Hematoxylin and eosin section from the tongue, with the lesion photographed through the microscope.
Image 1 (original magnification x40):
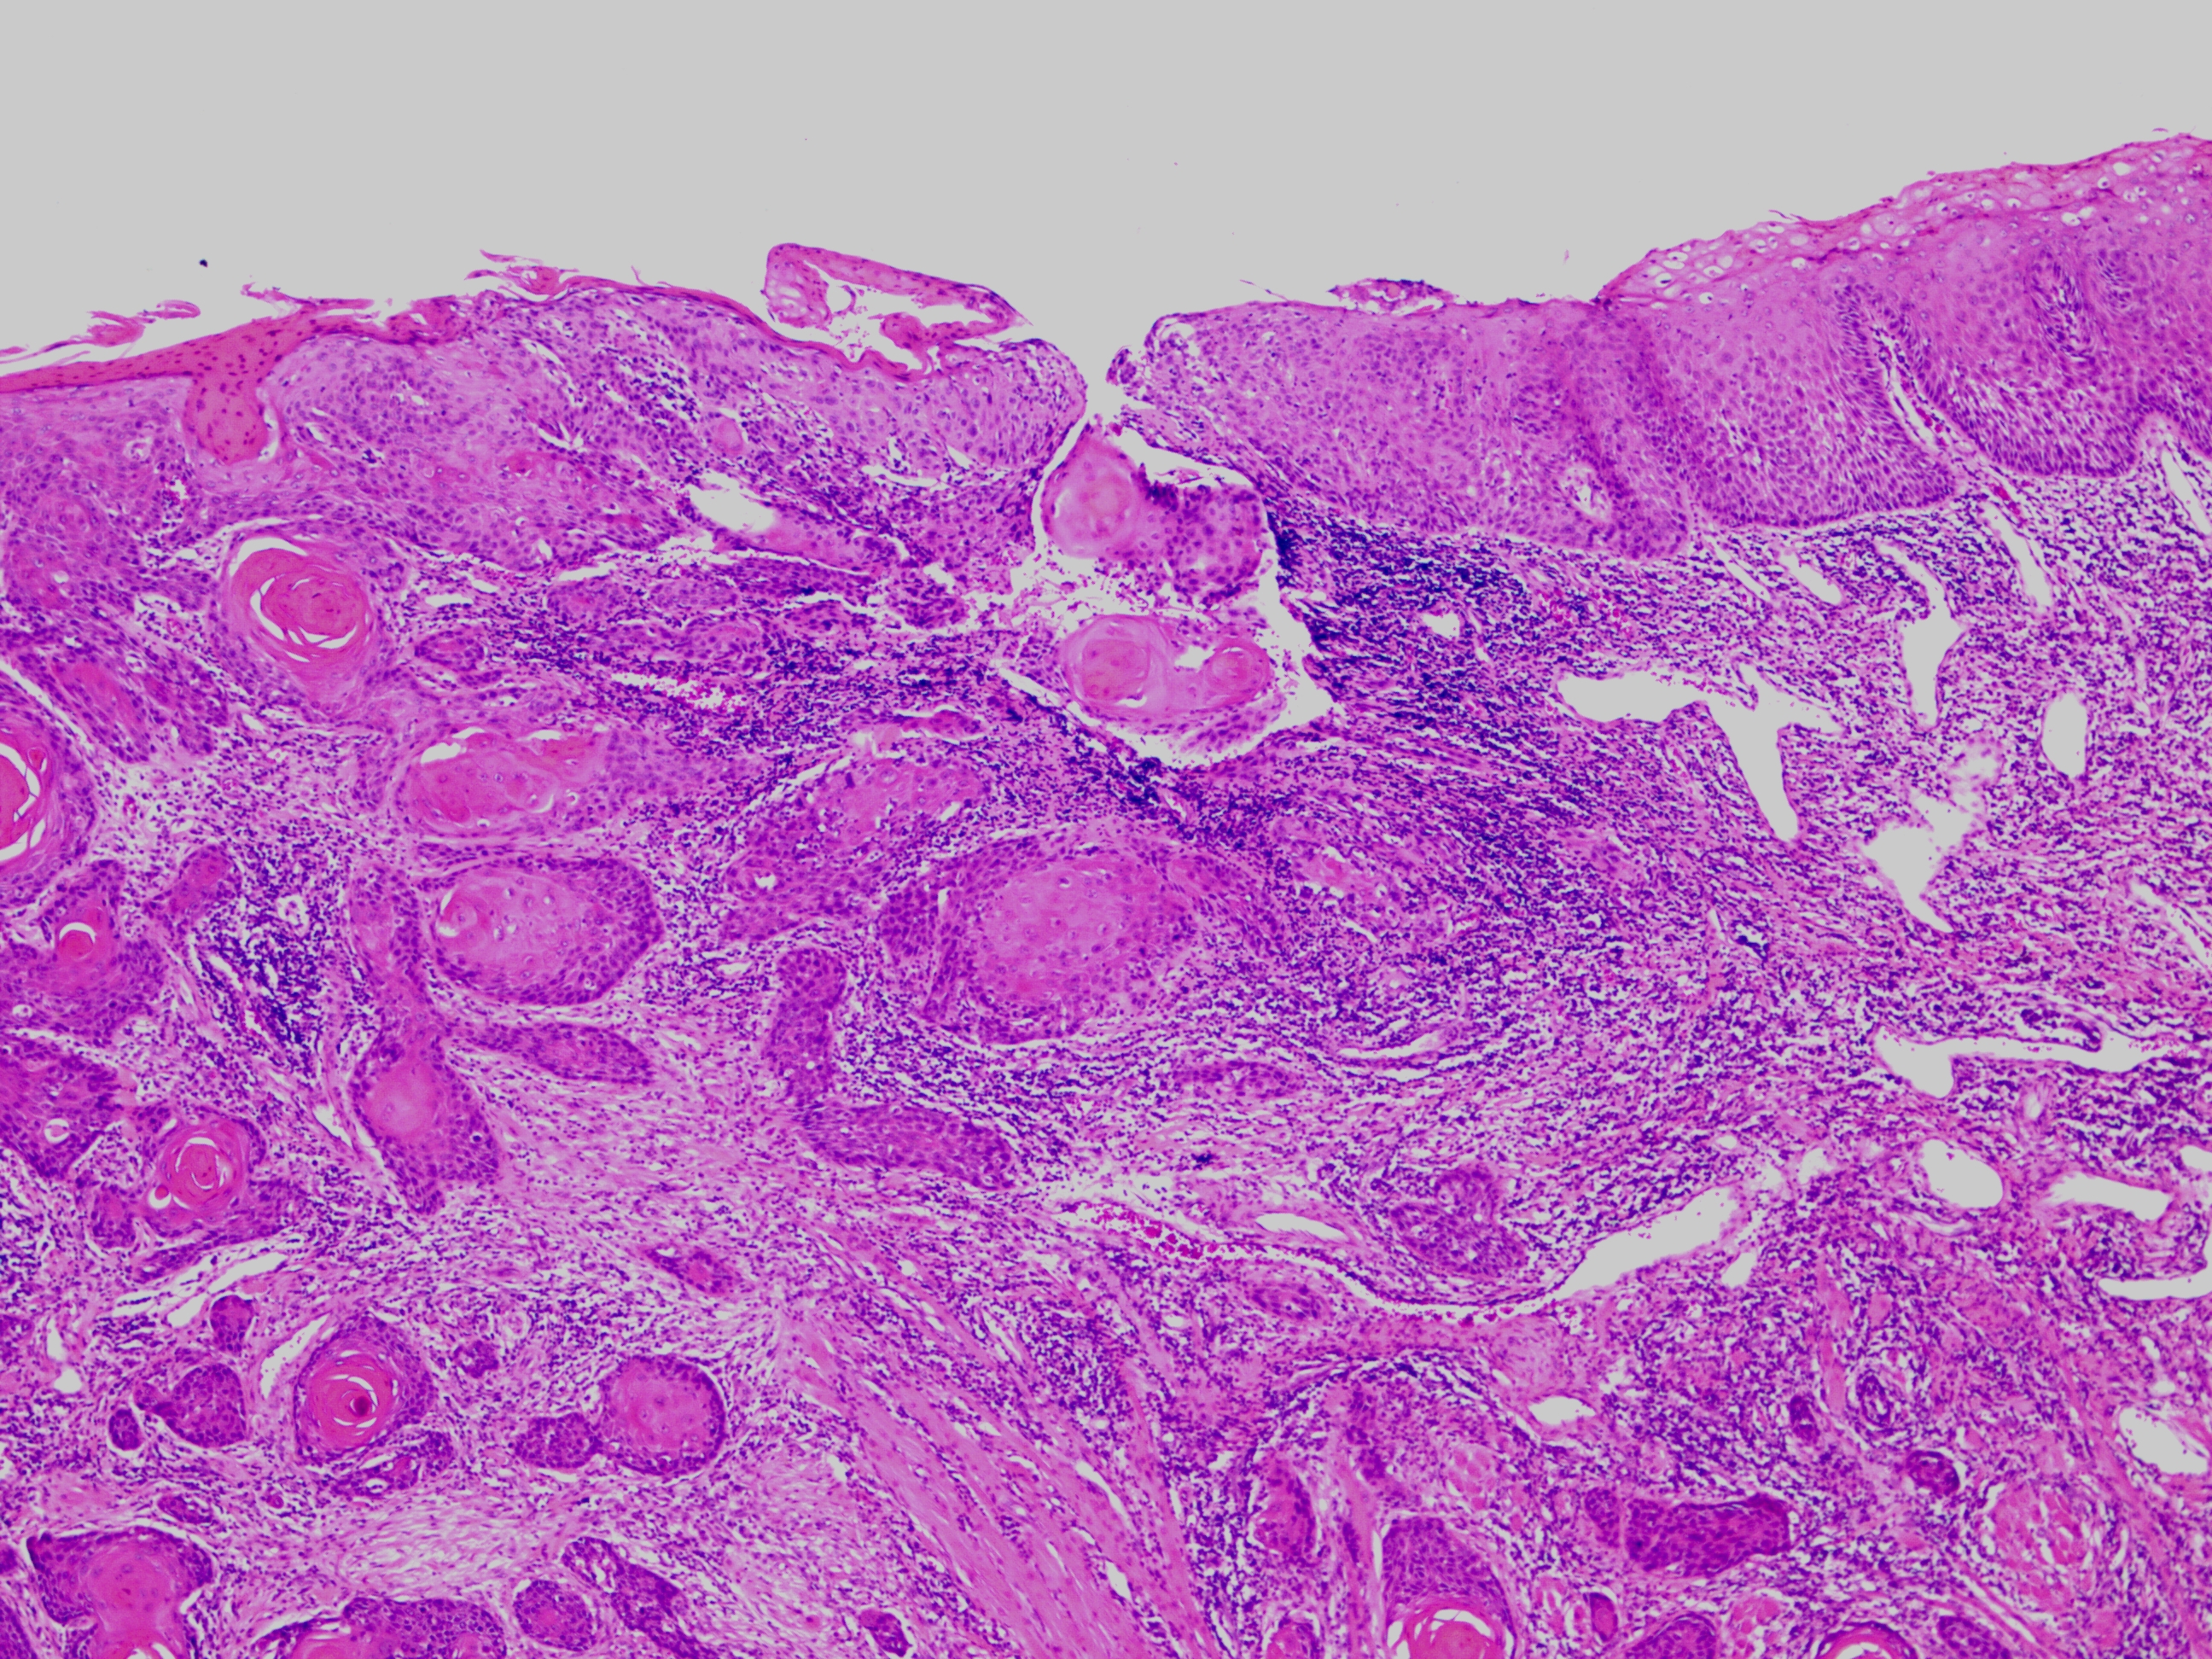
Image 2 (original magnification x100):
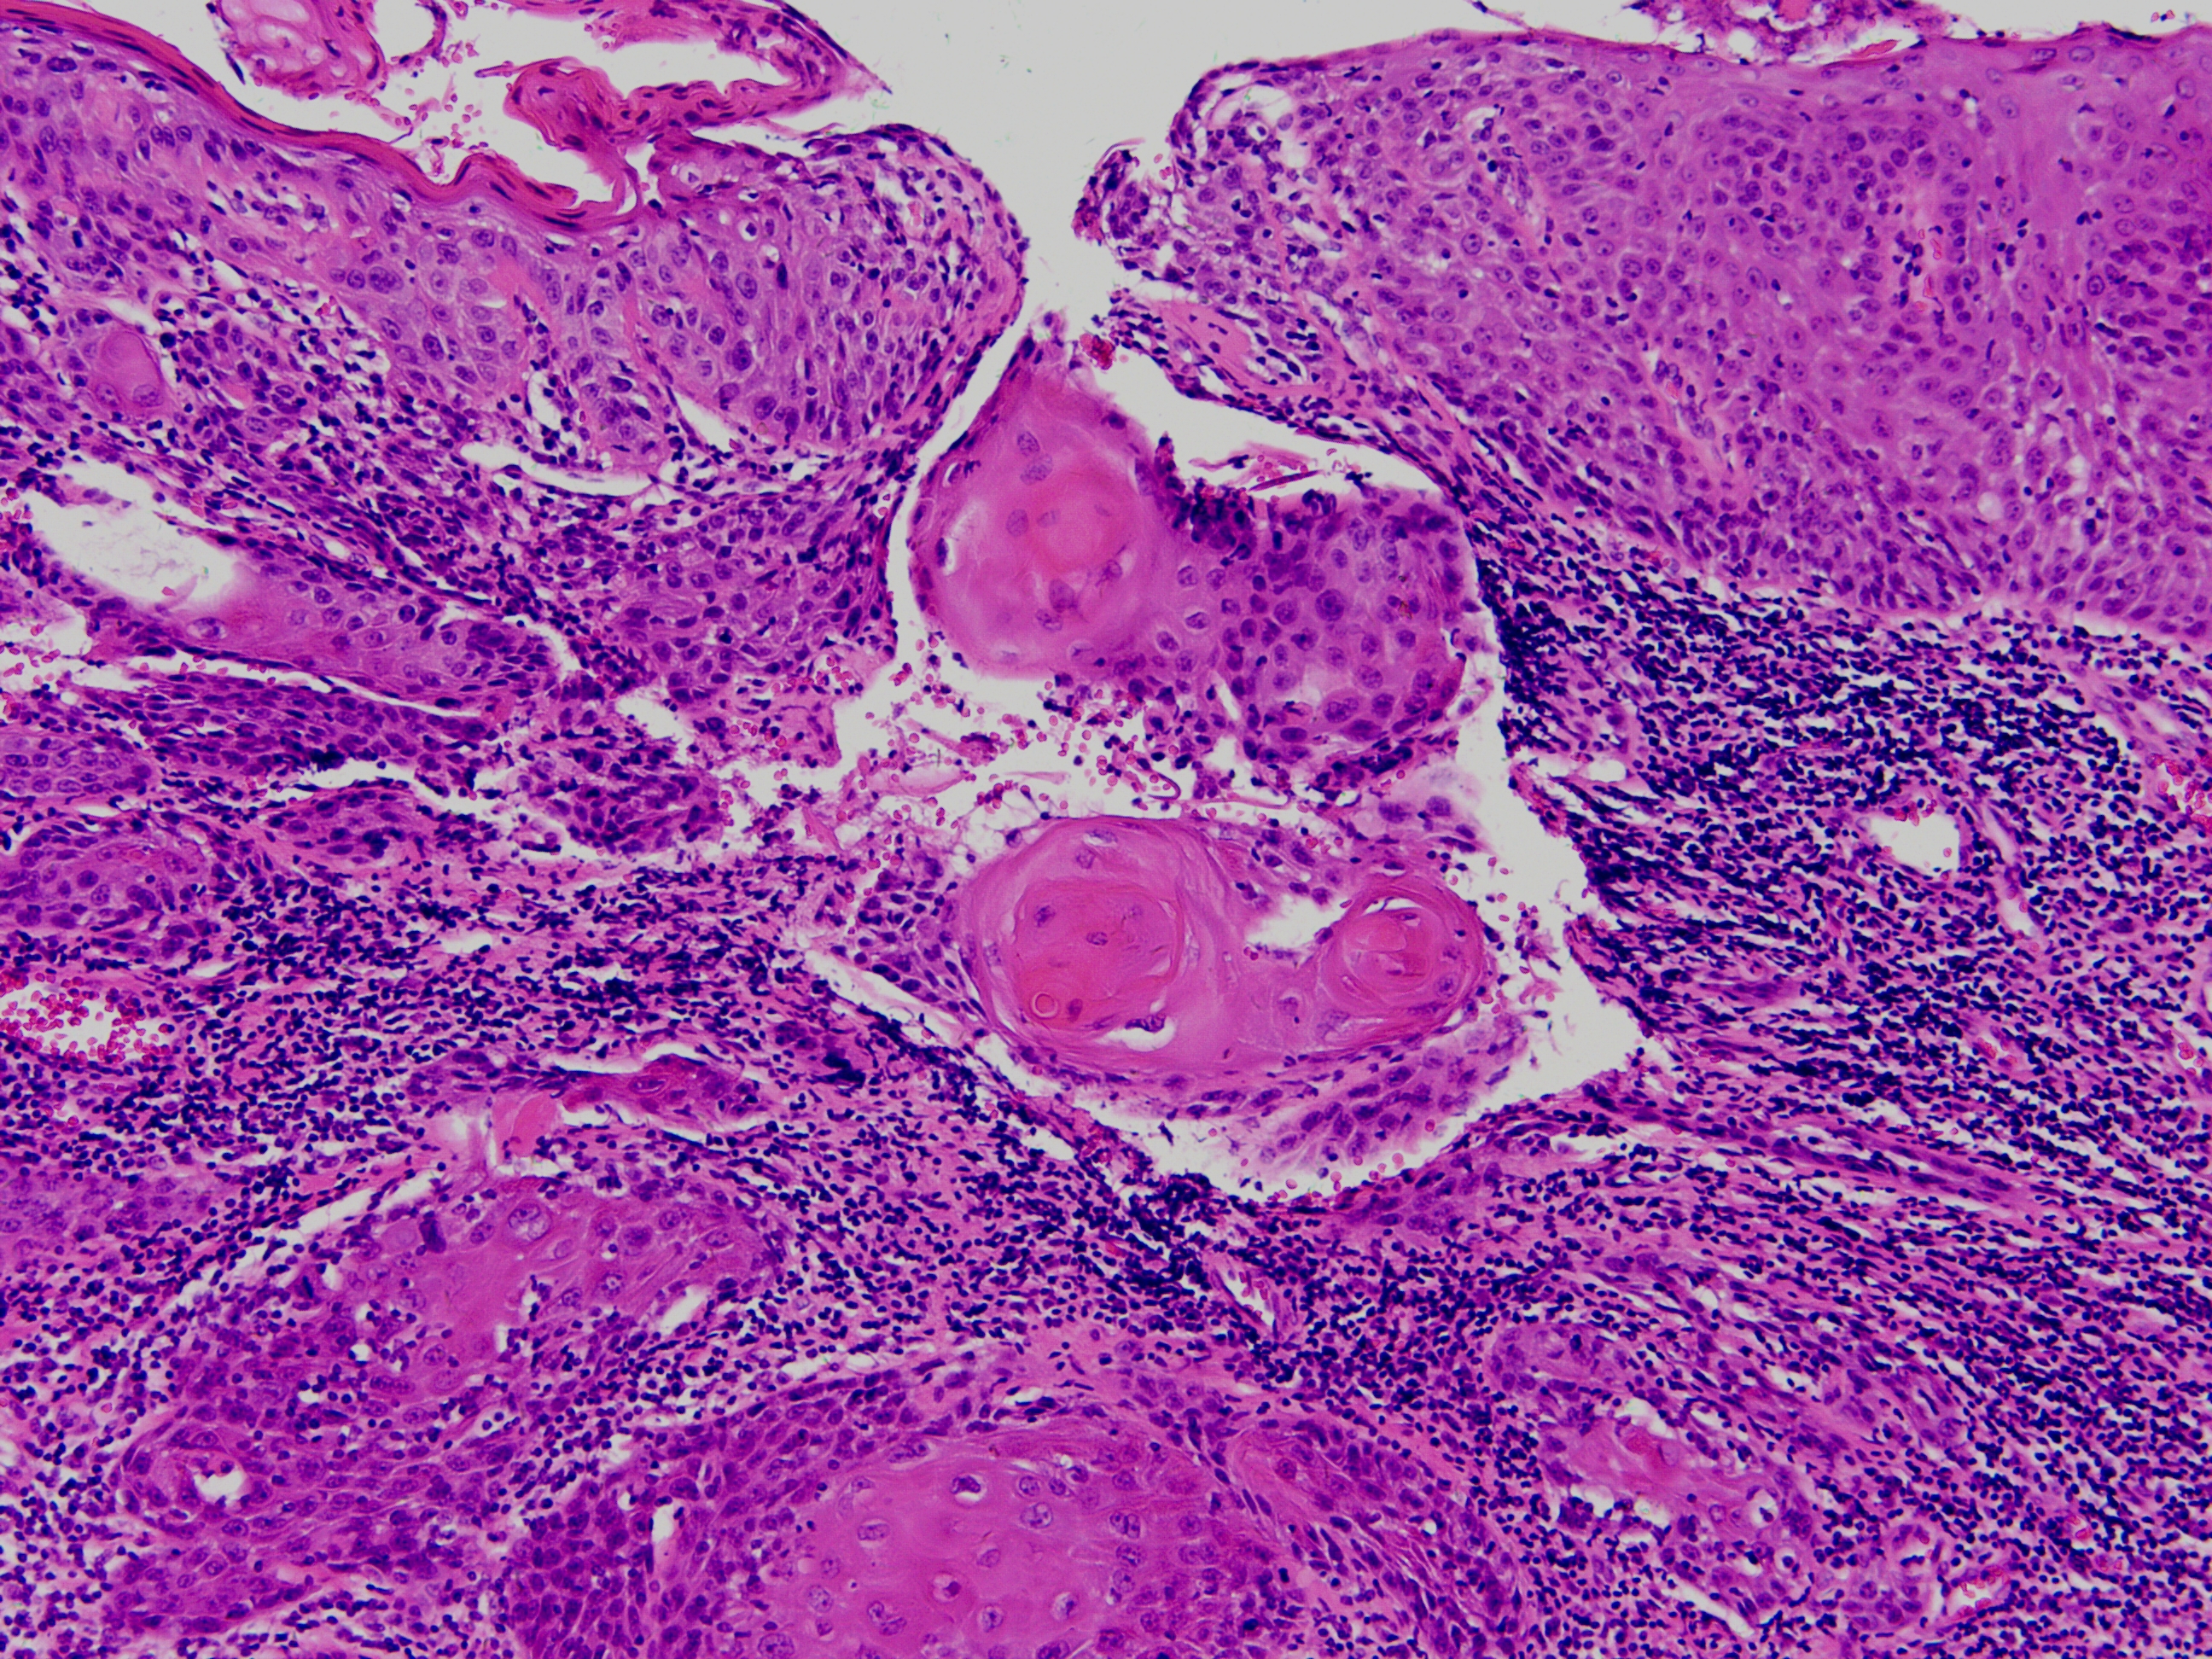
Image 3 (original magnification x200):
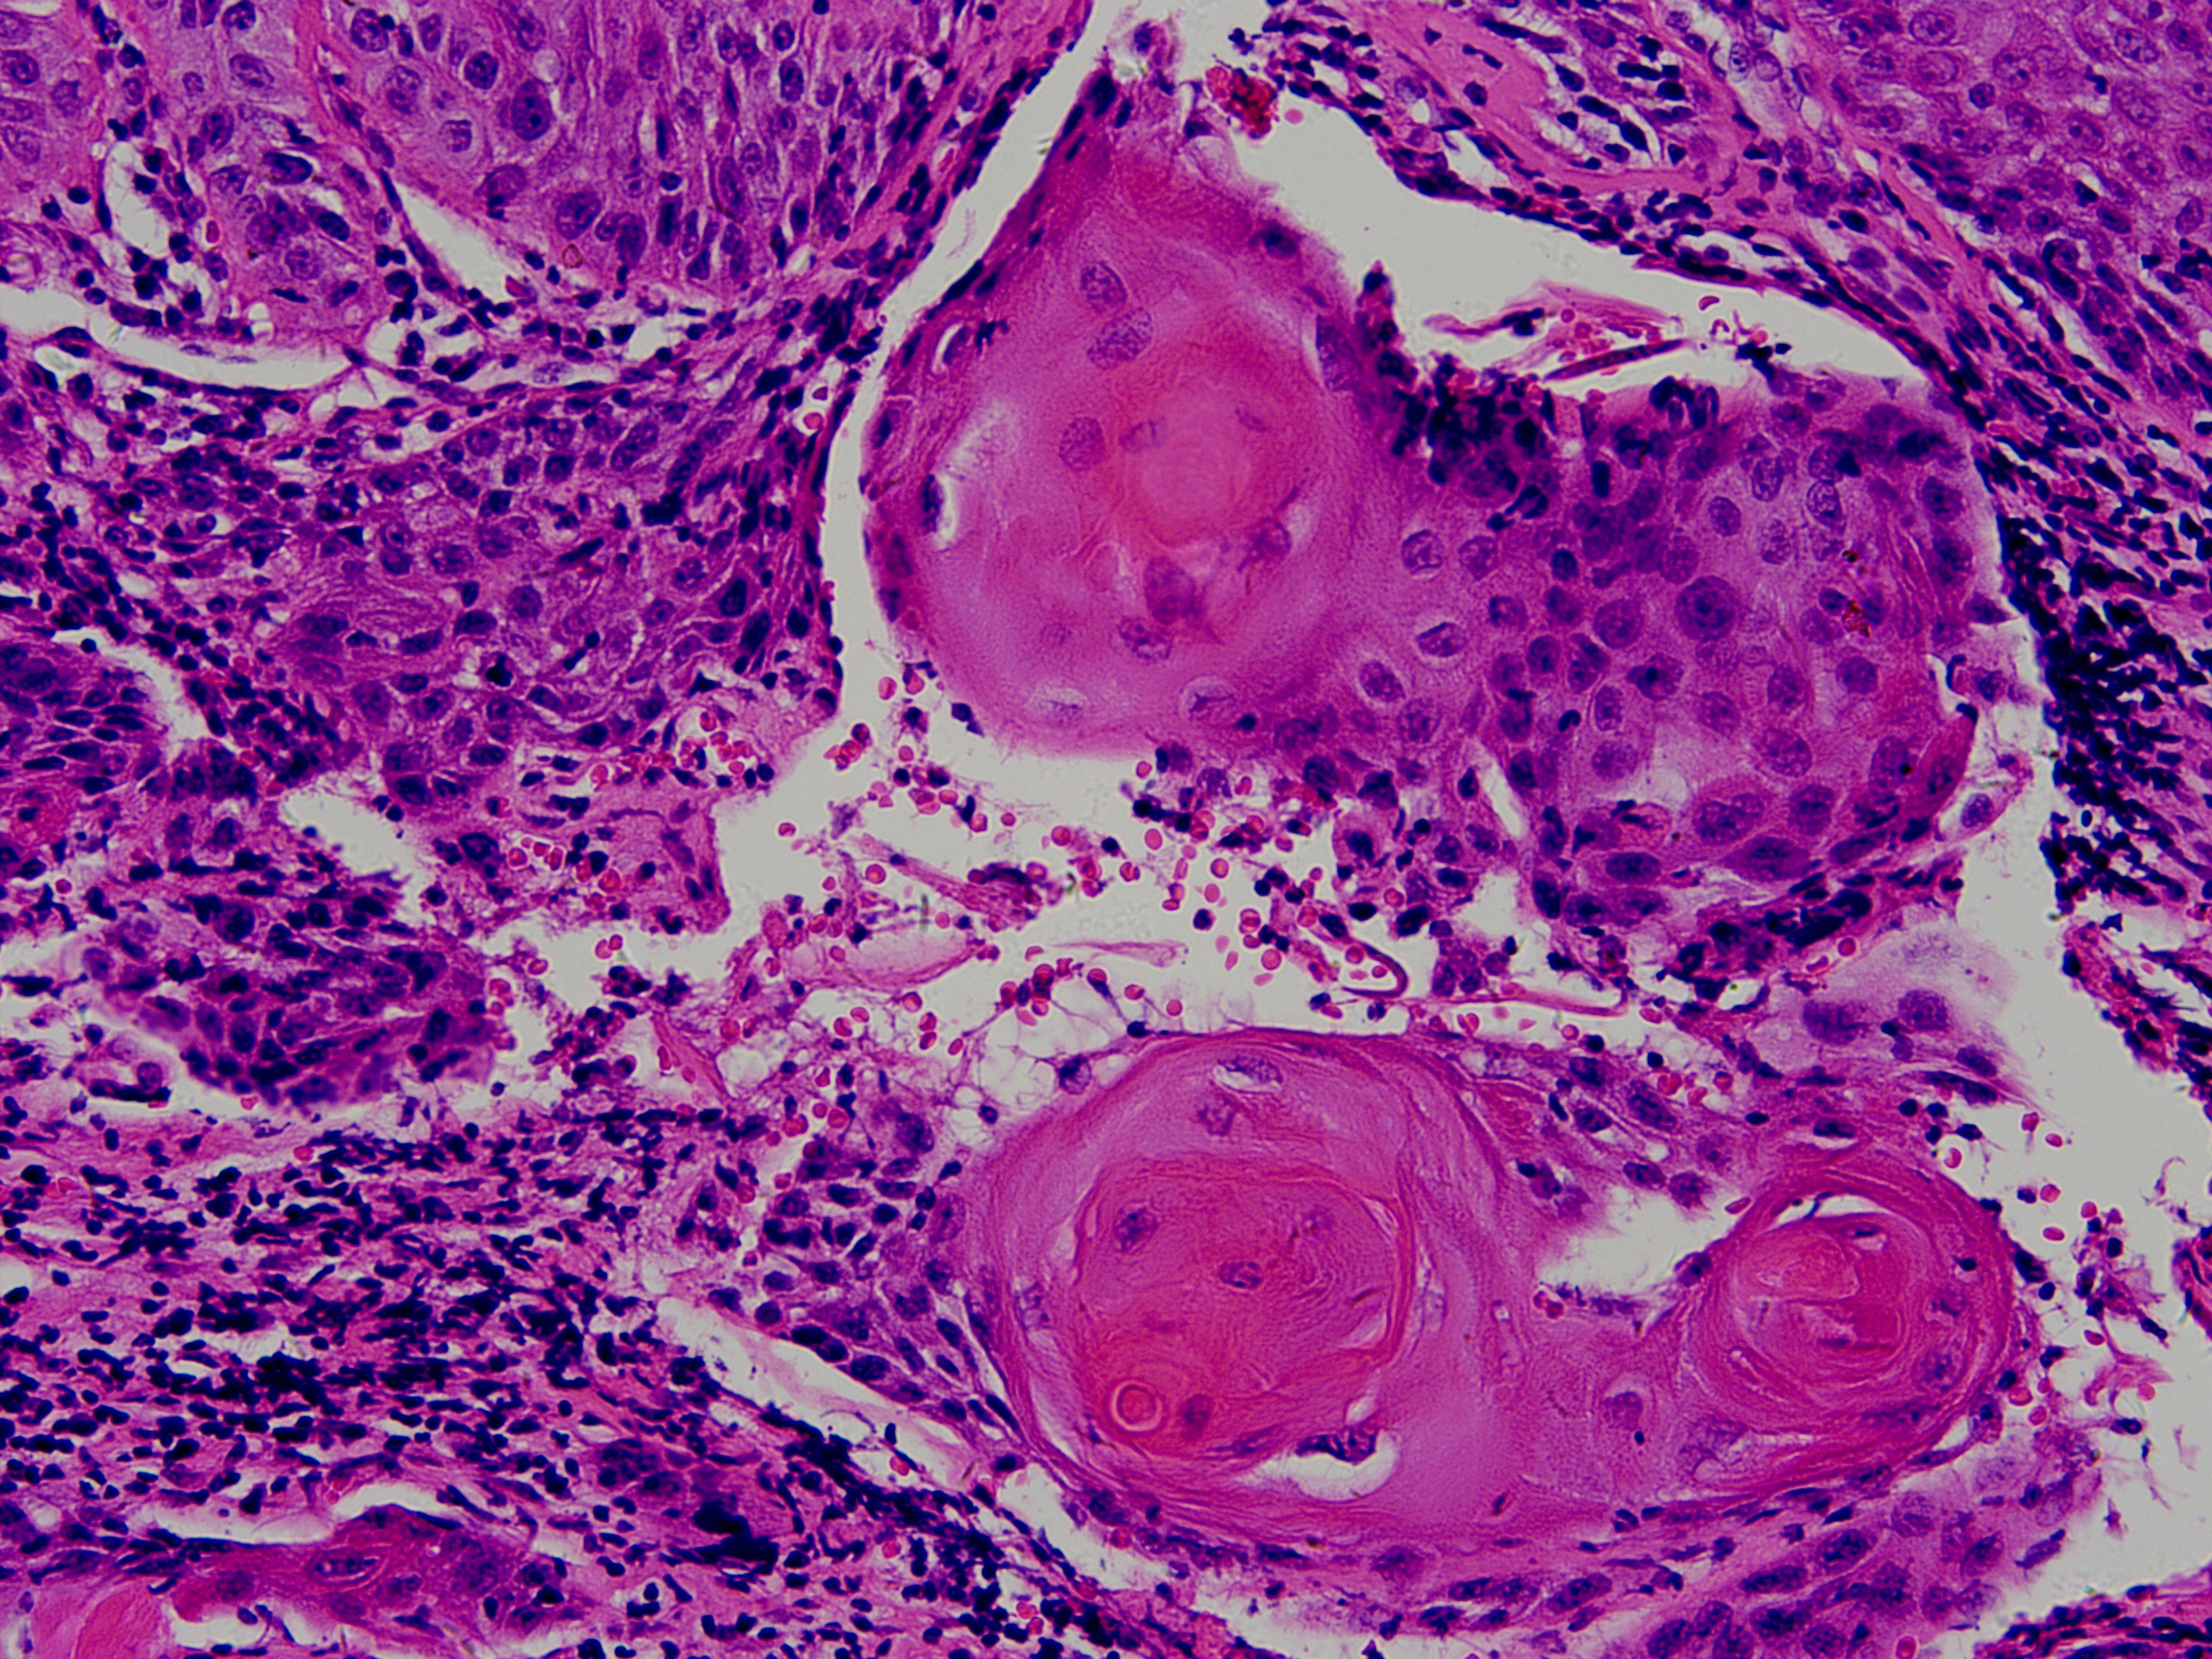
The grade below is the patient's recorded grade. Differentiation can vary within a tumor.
Diagnosis: squamous cell carcinoma
Tumor differentiation: moderately differentiated